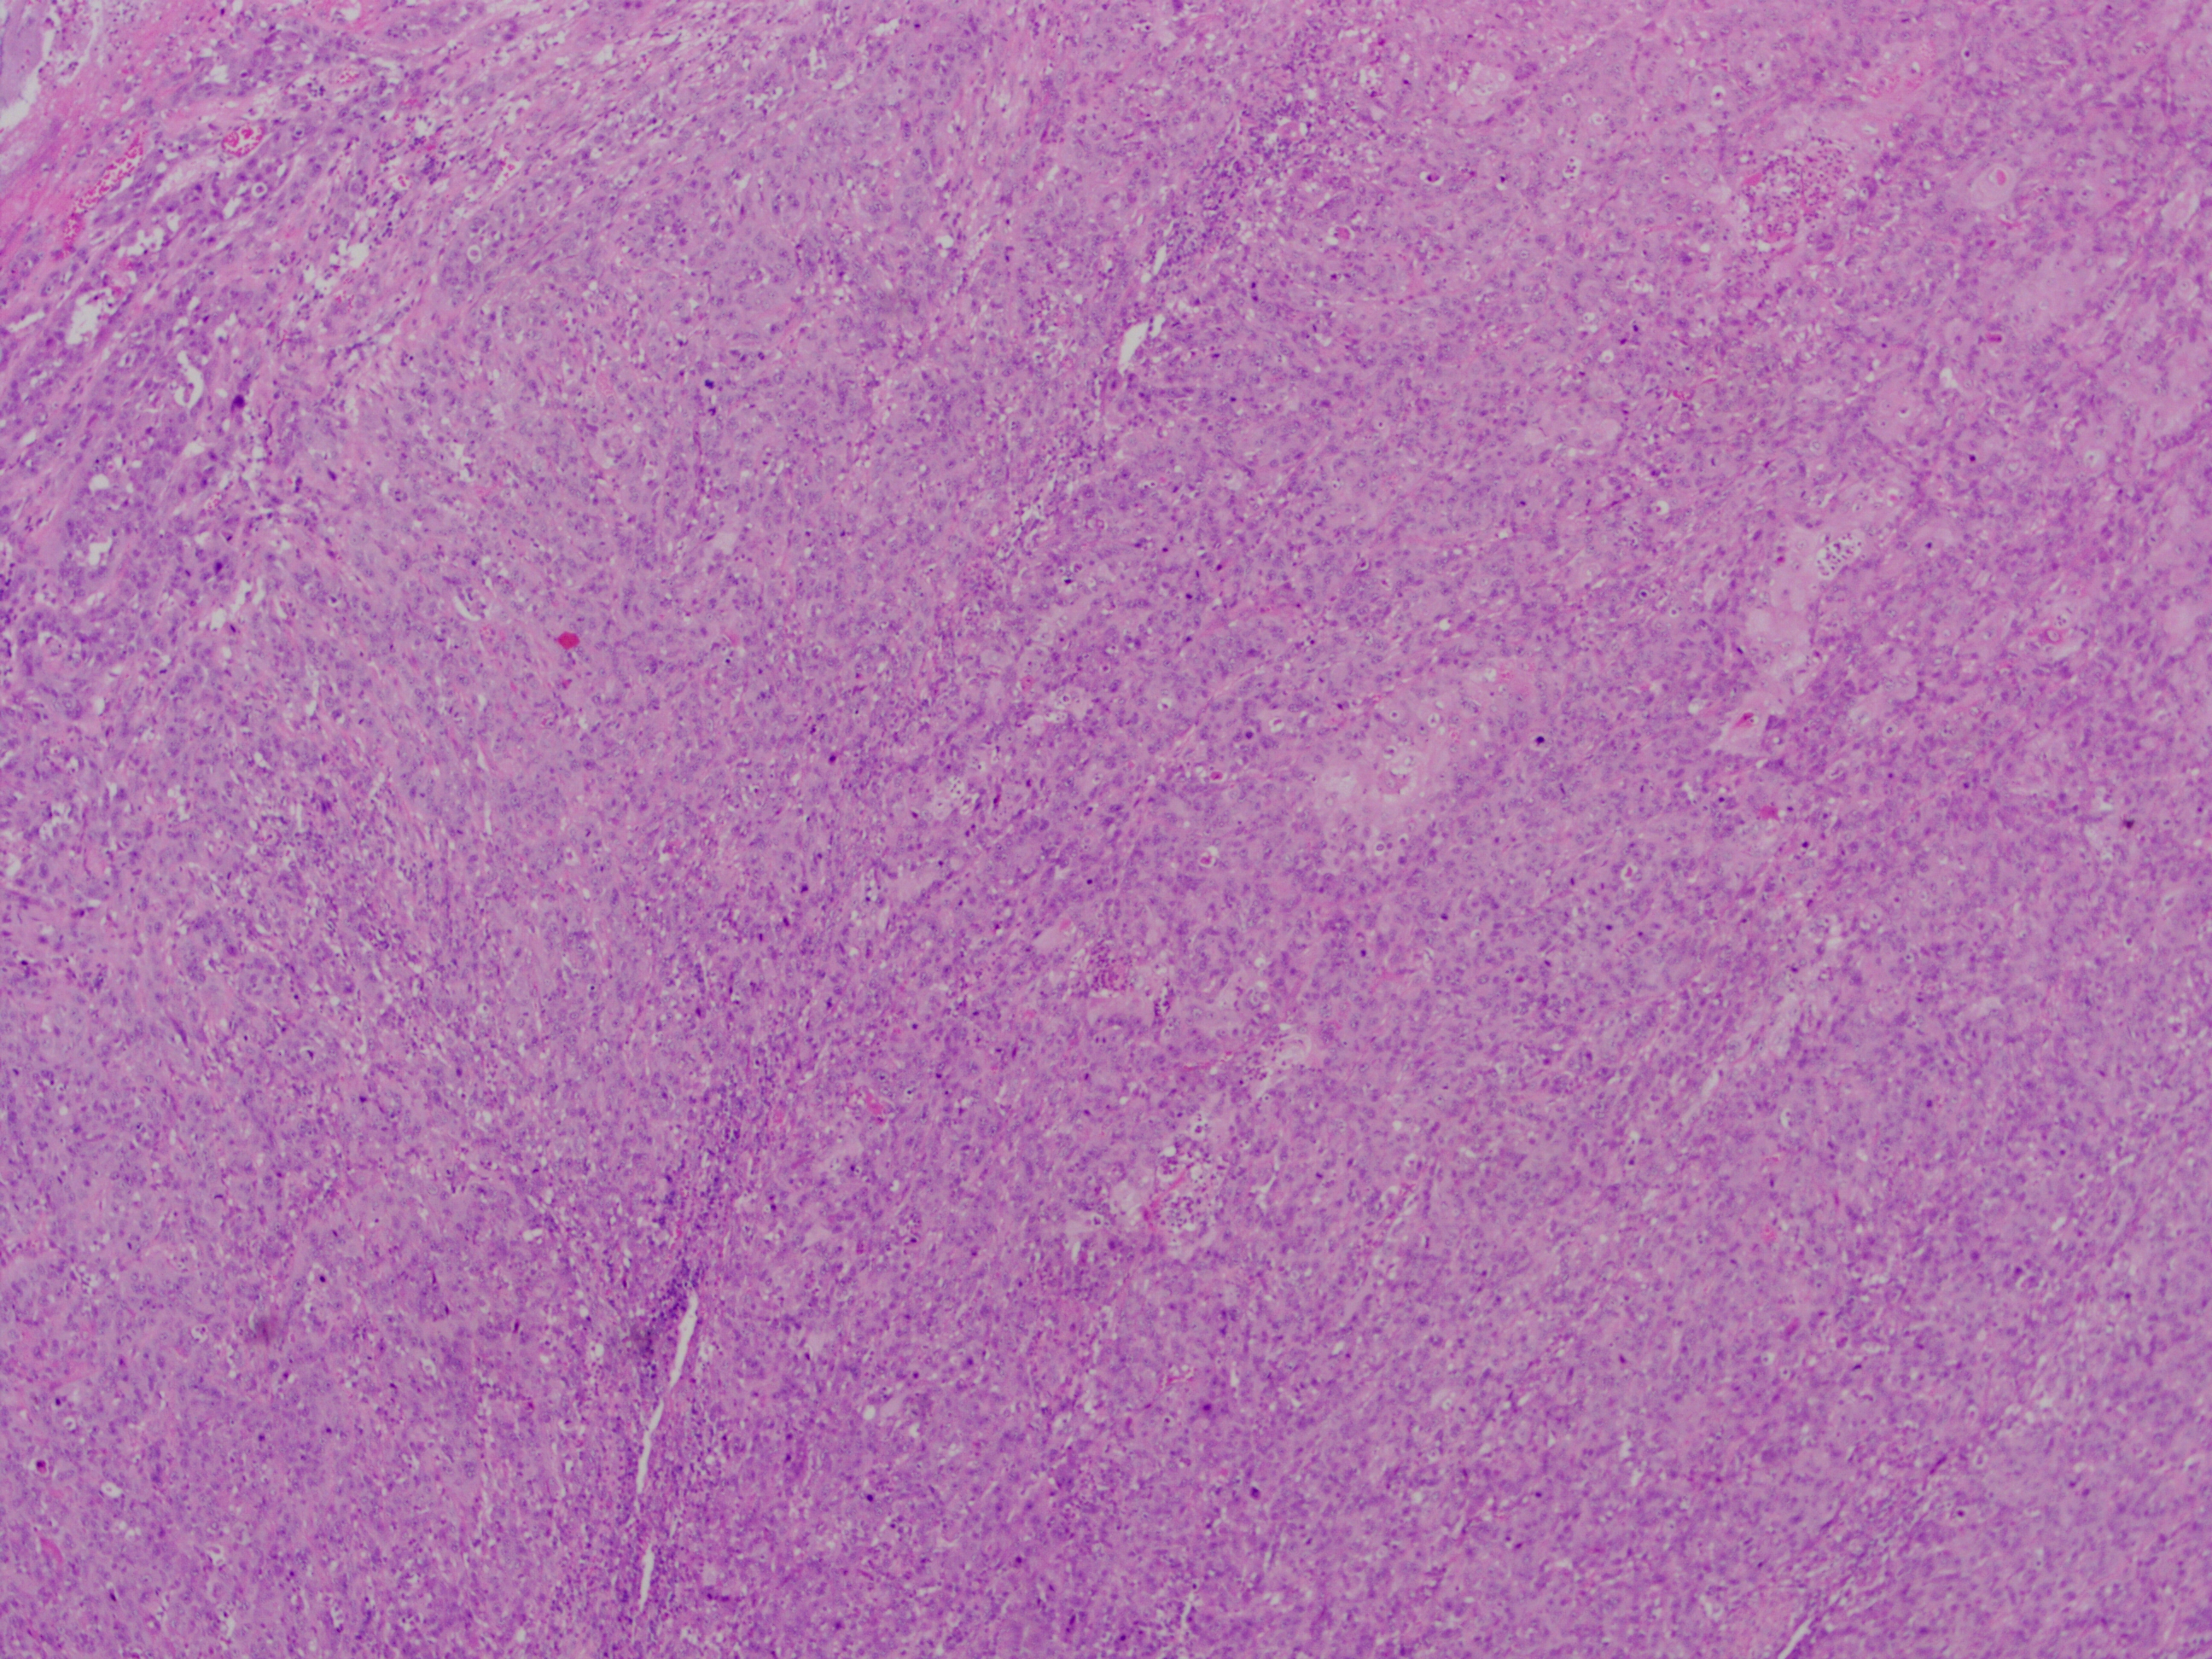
(H&E, original magnification ×40)
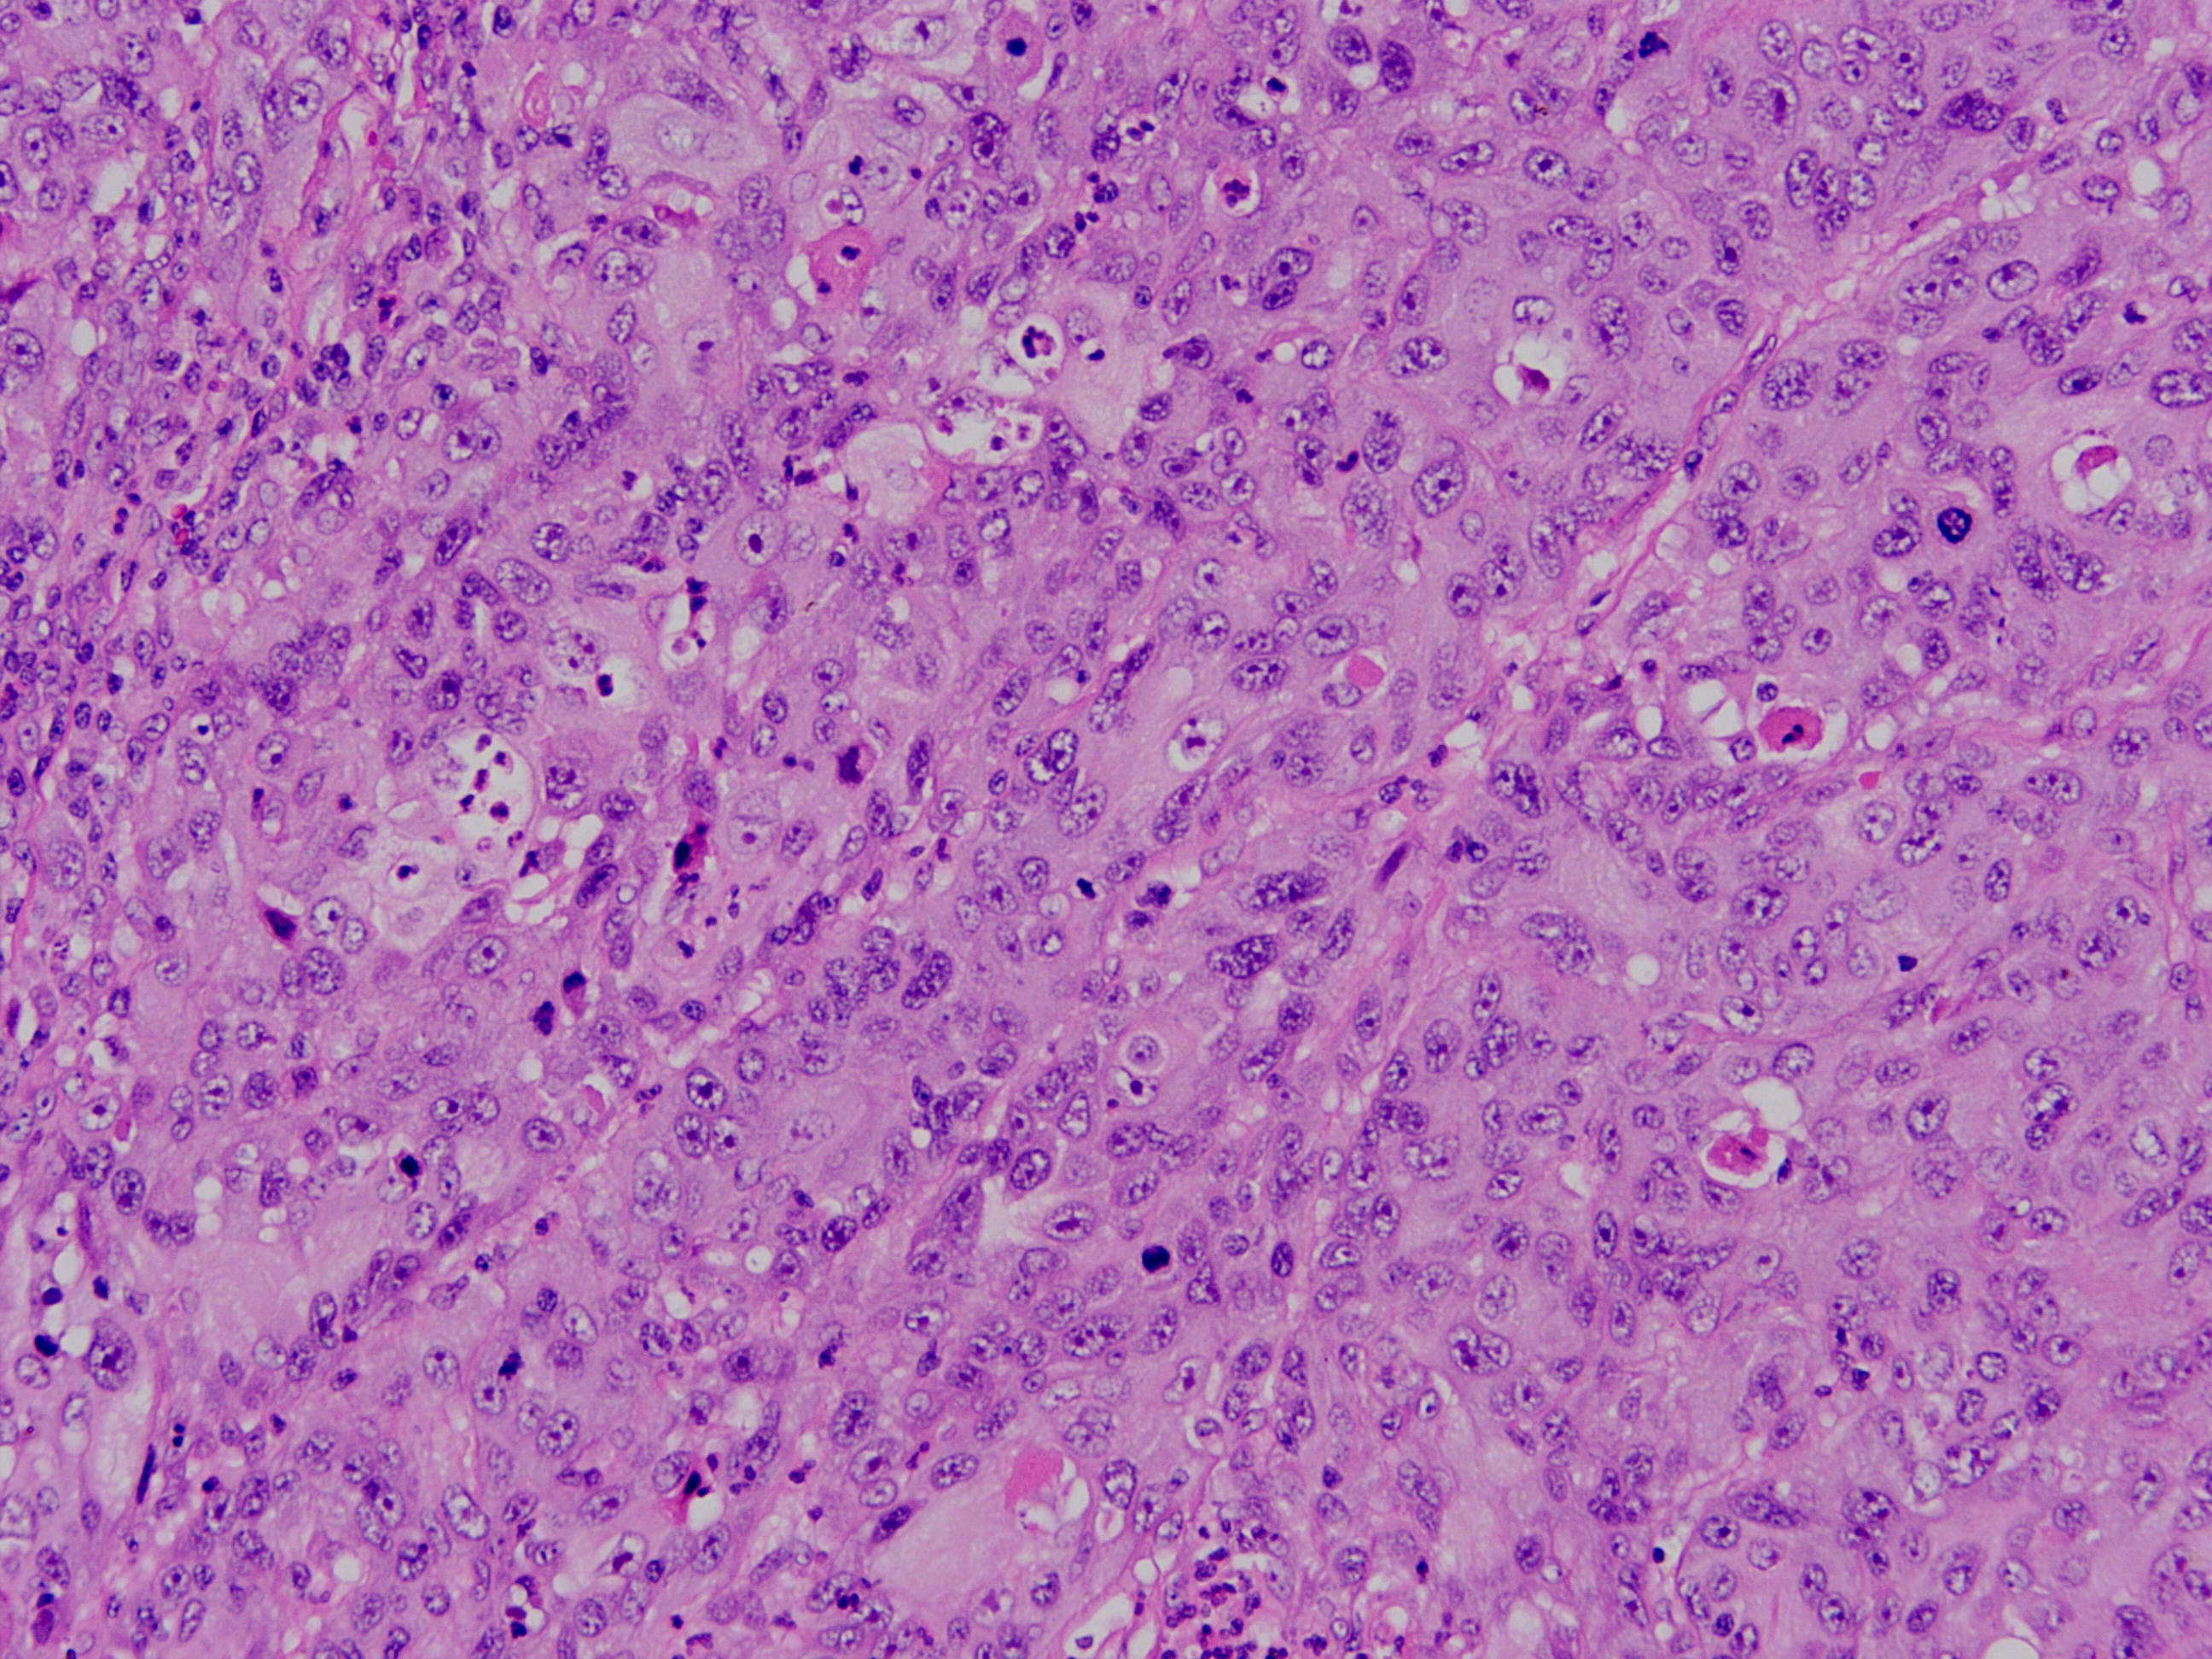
(H&E, original magnification ×200)
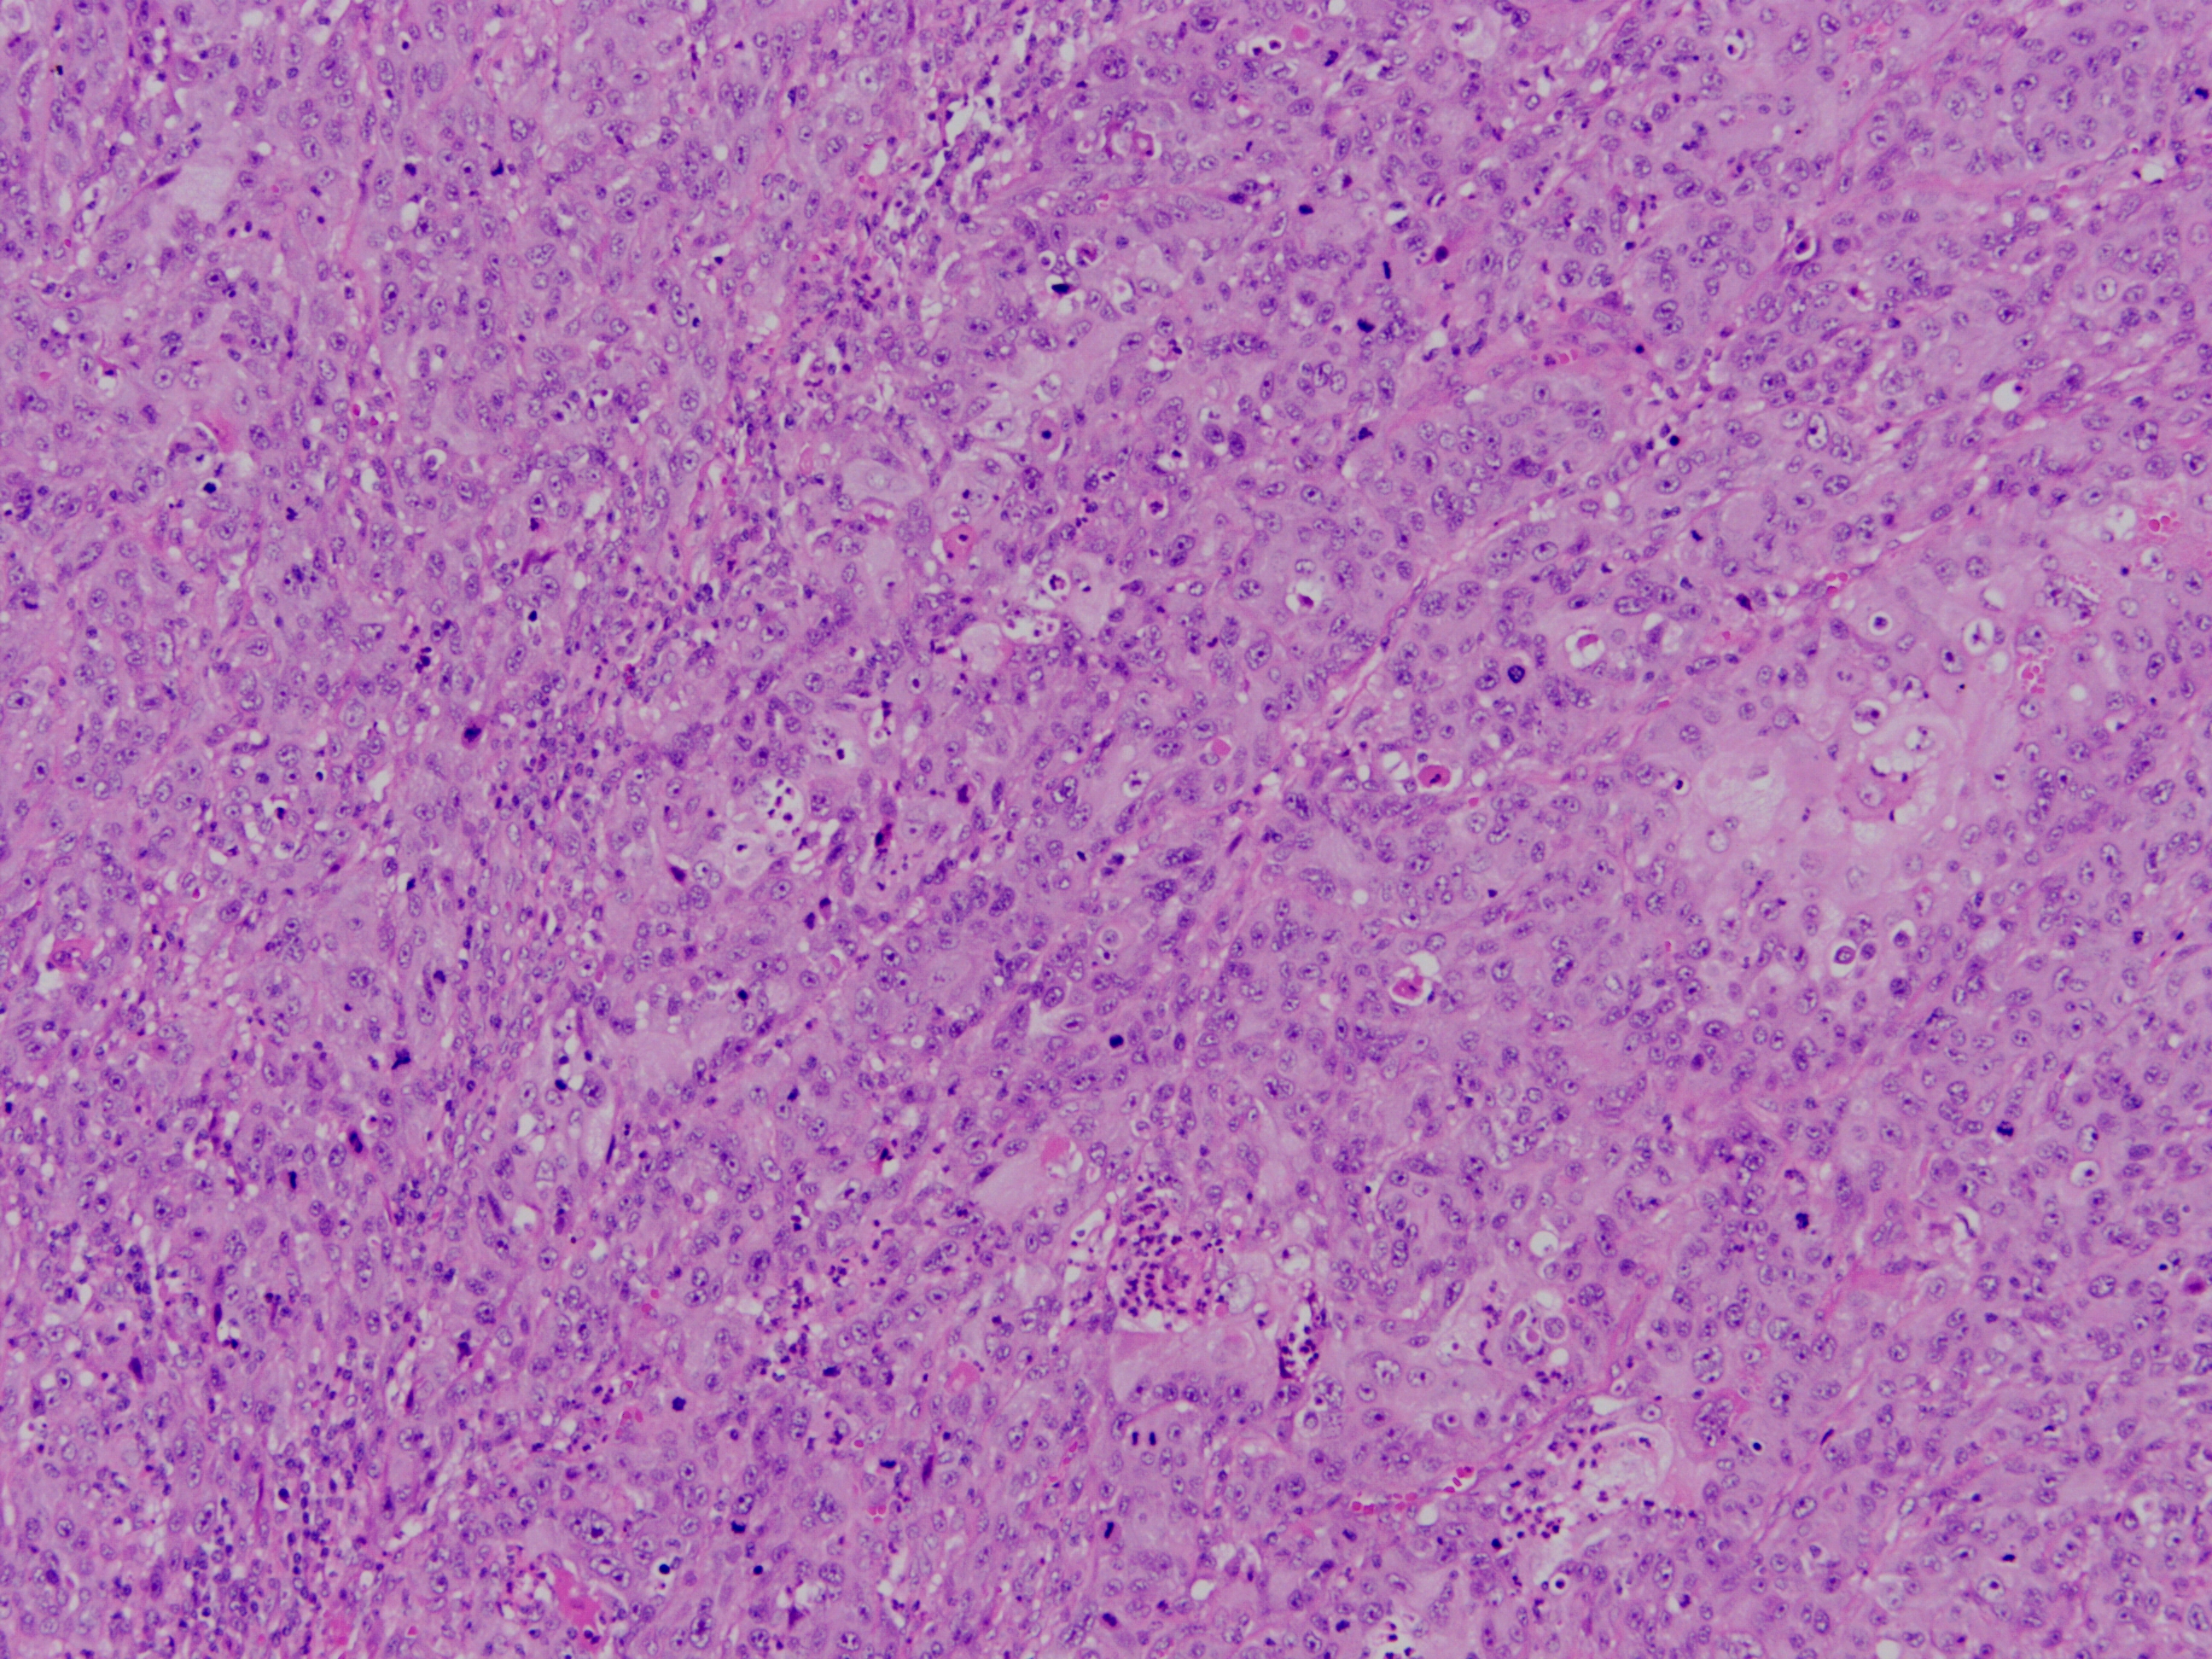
(H&E, original magnification ×100)
Histology of a lesion of the gingiva or jaw (H&E). The pathologist photographed the core of the tumor.
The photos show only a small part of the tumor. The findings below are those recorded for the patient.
The patient's tumor was reported as squamous cell carcinoma (SCC), poorly differentiated. The record shows no vascular invasion, perineural invasion (PNI) or metastasis to head and neck lymph nodes. The surgical margin was recorded as negative.